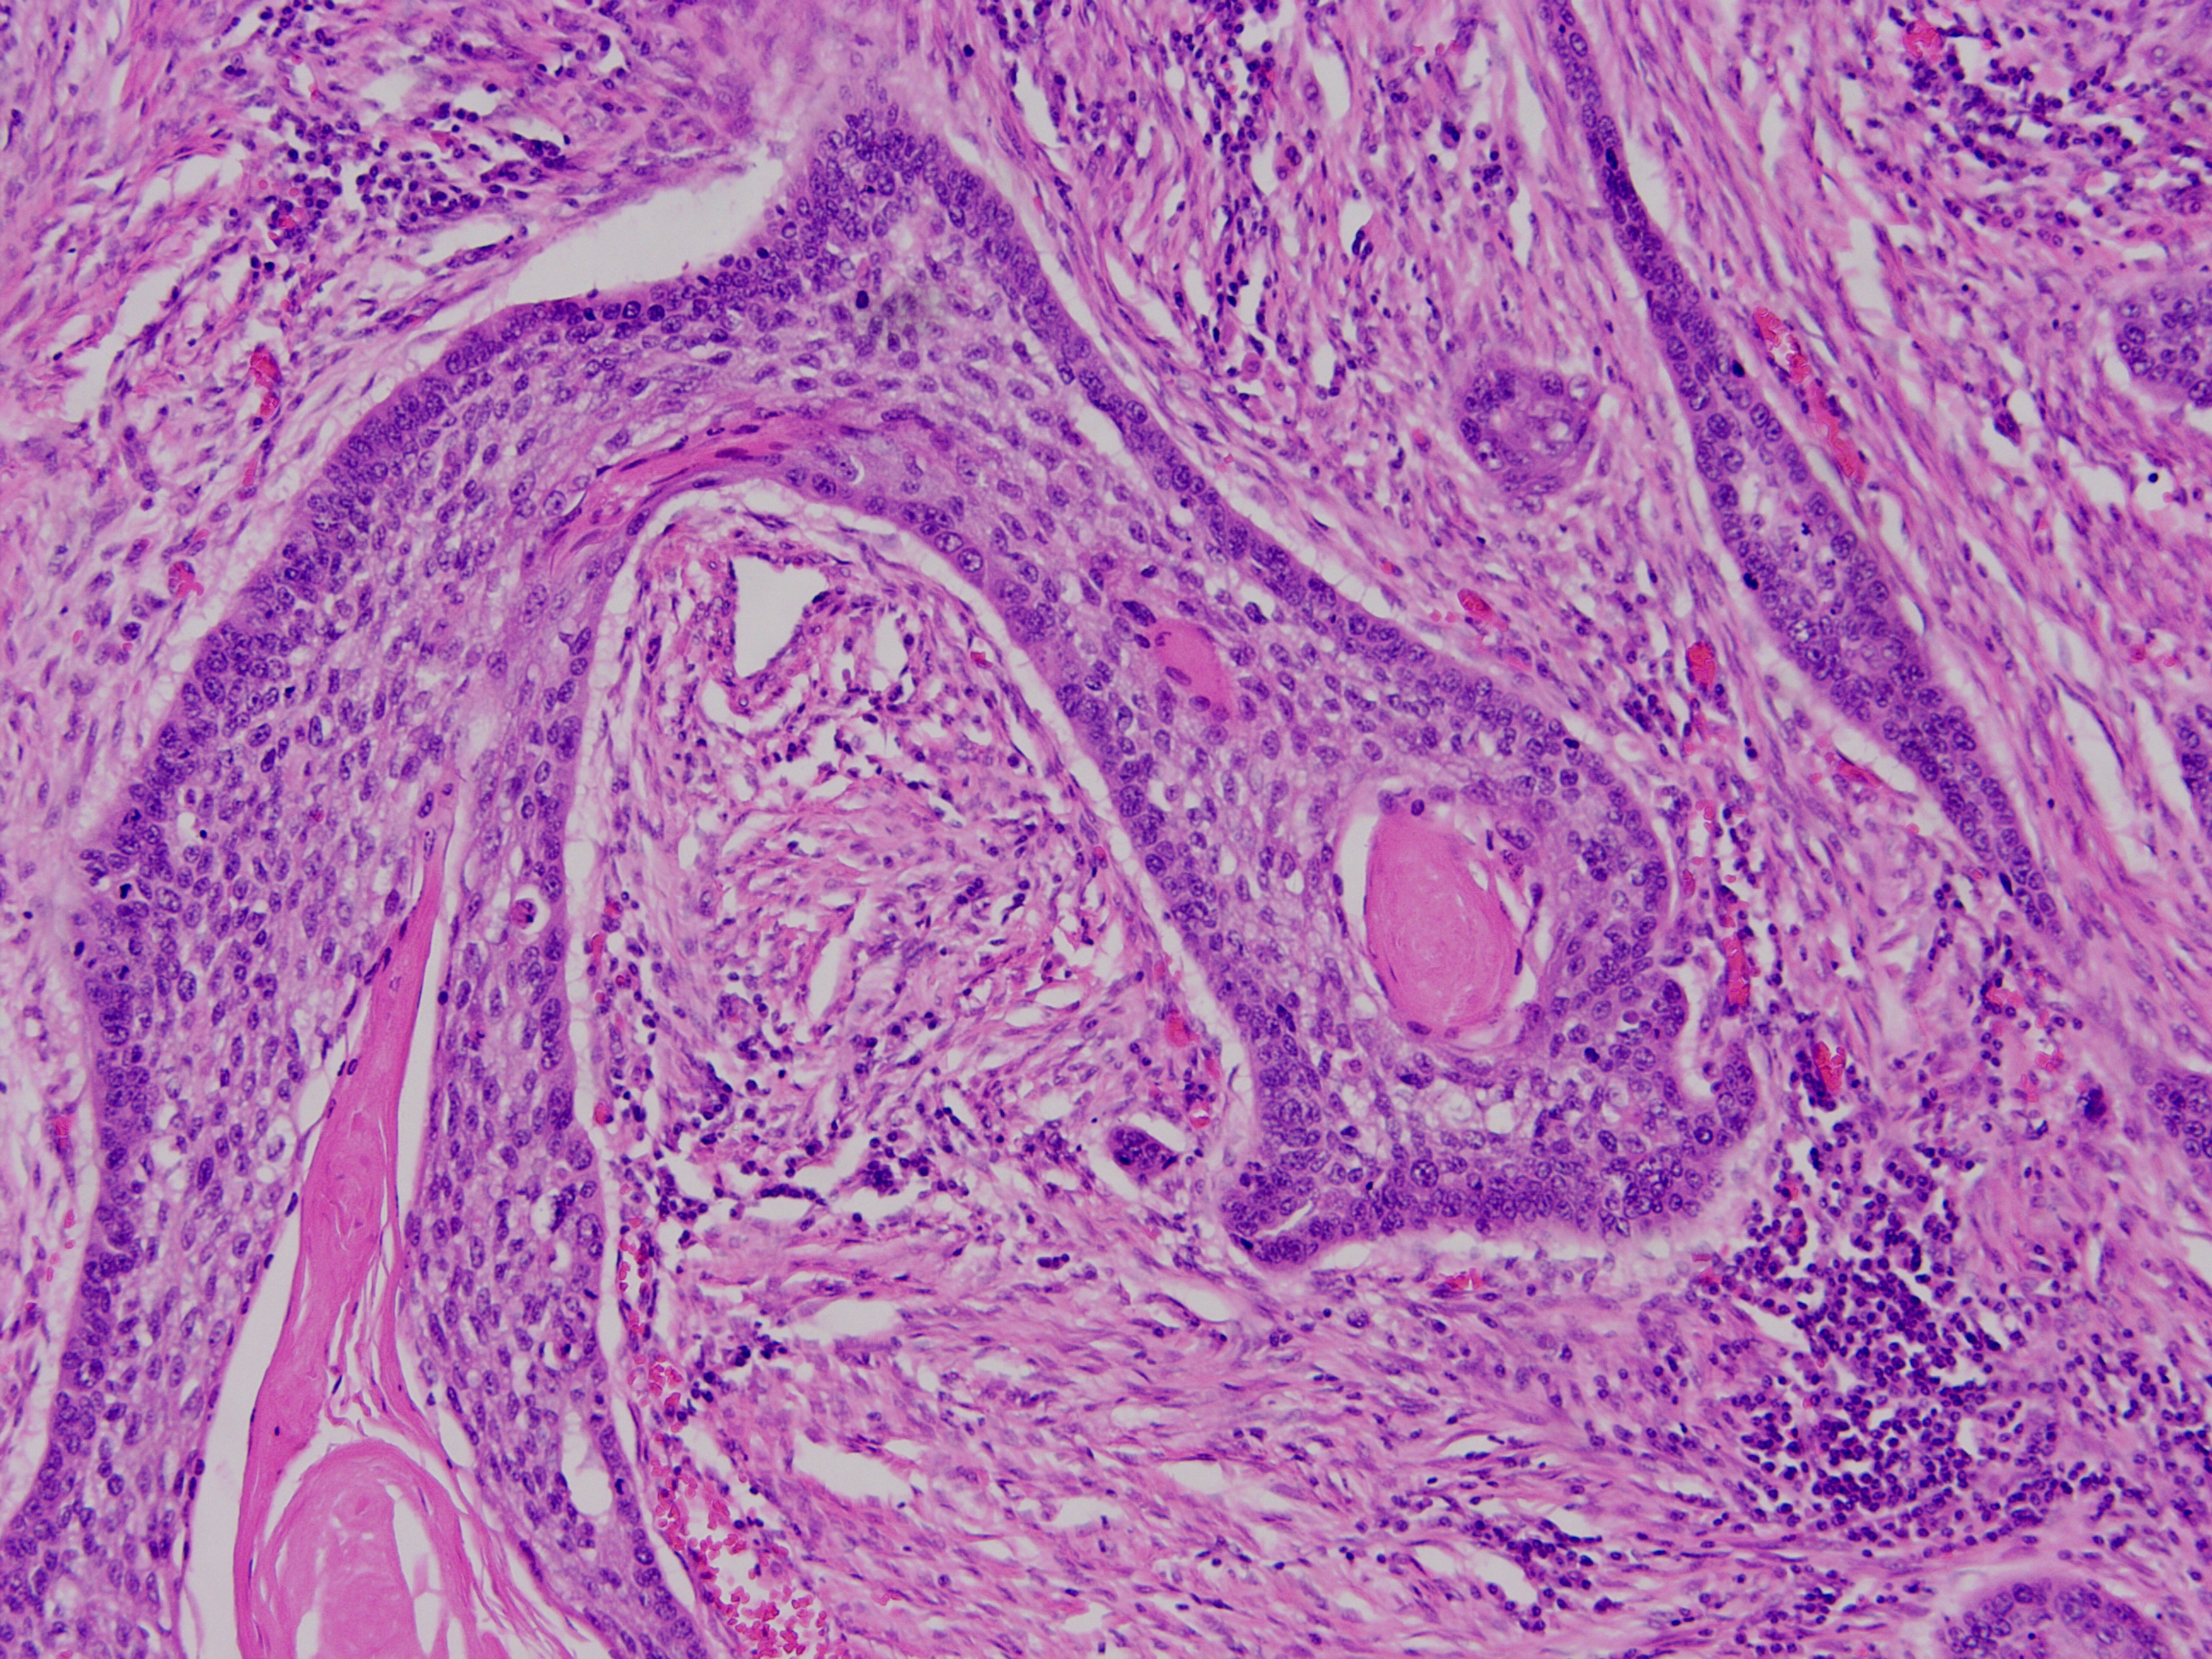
Above: 10× objective.
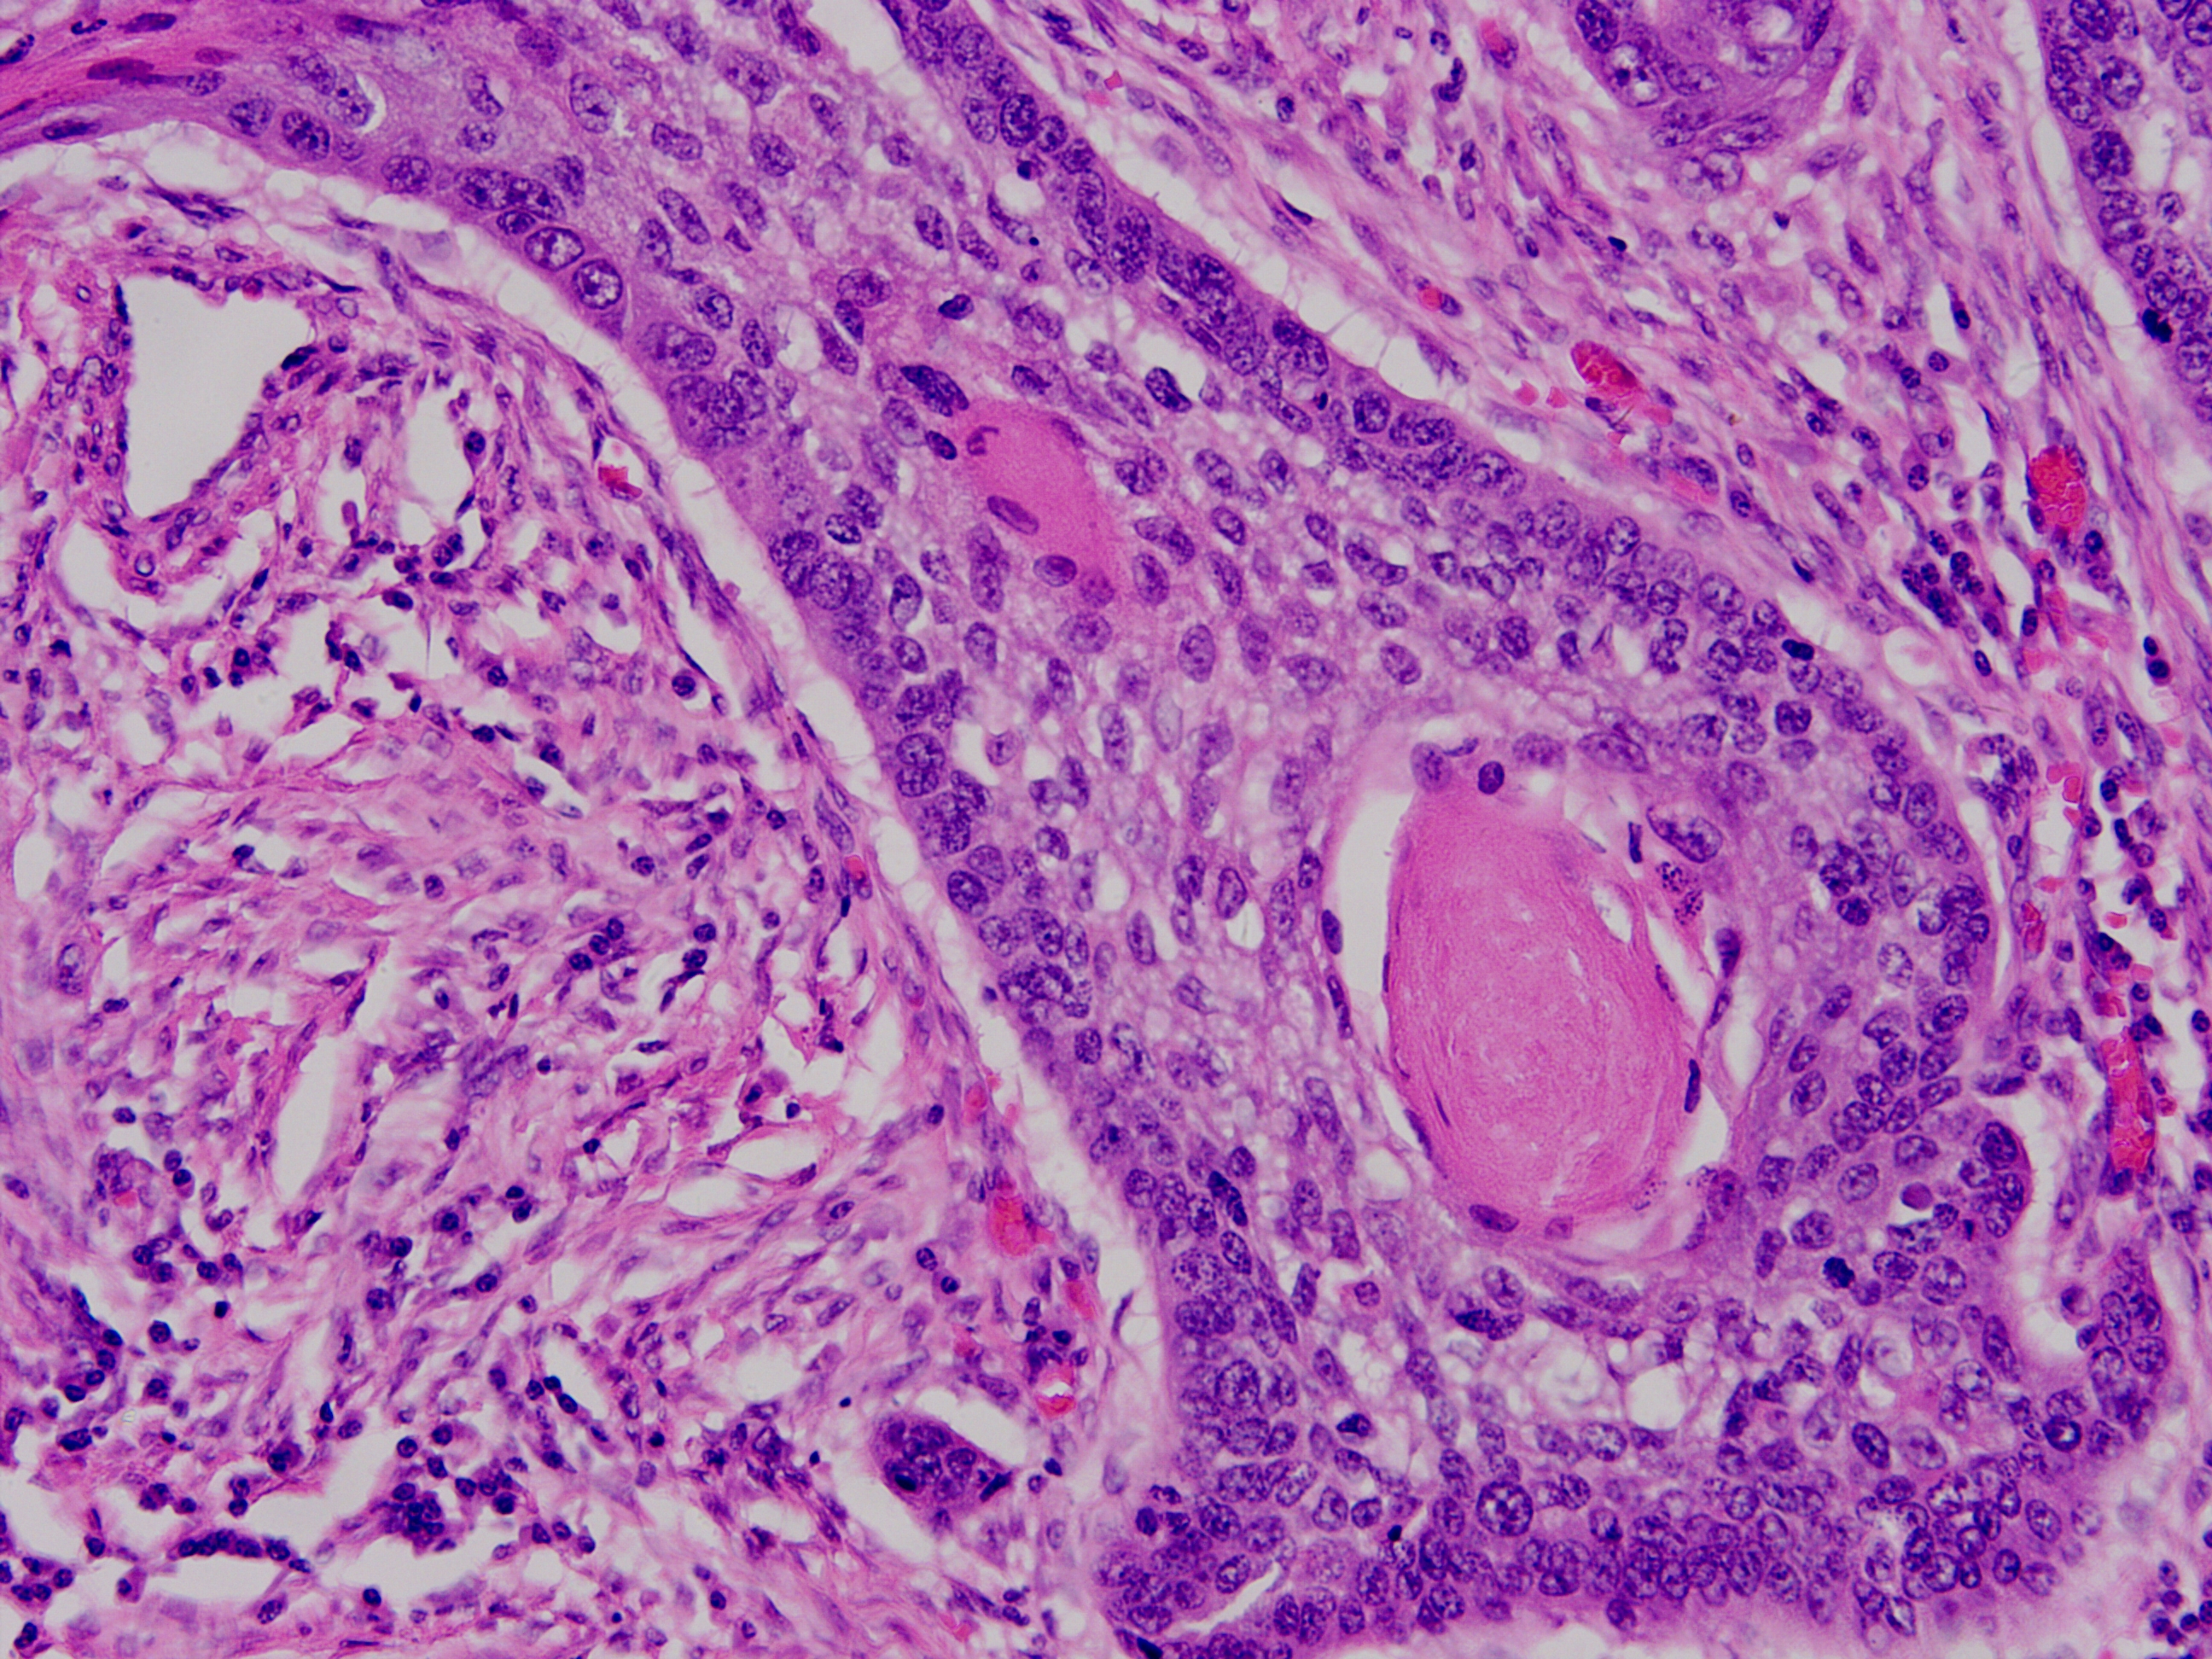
Above: 20× objective.
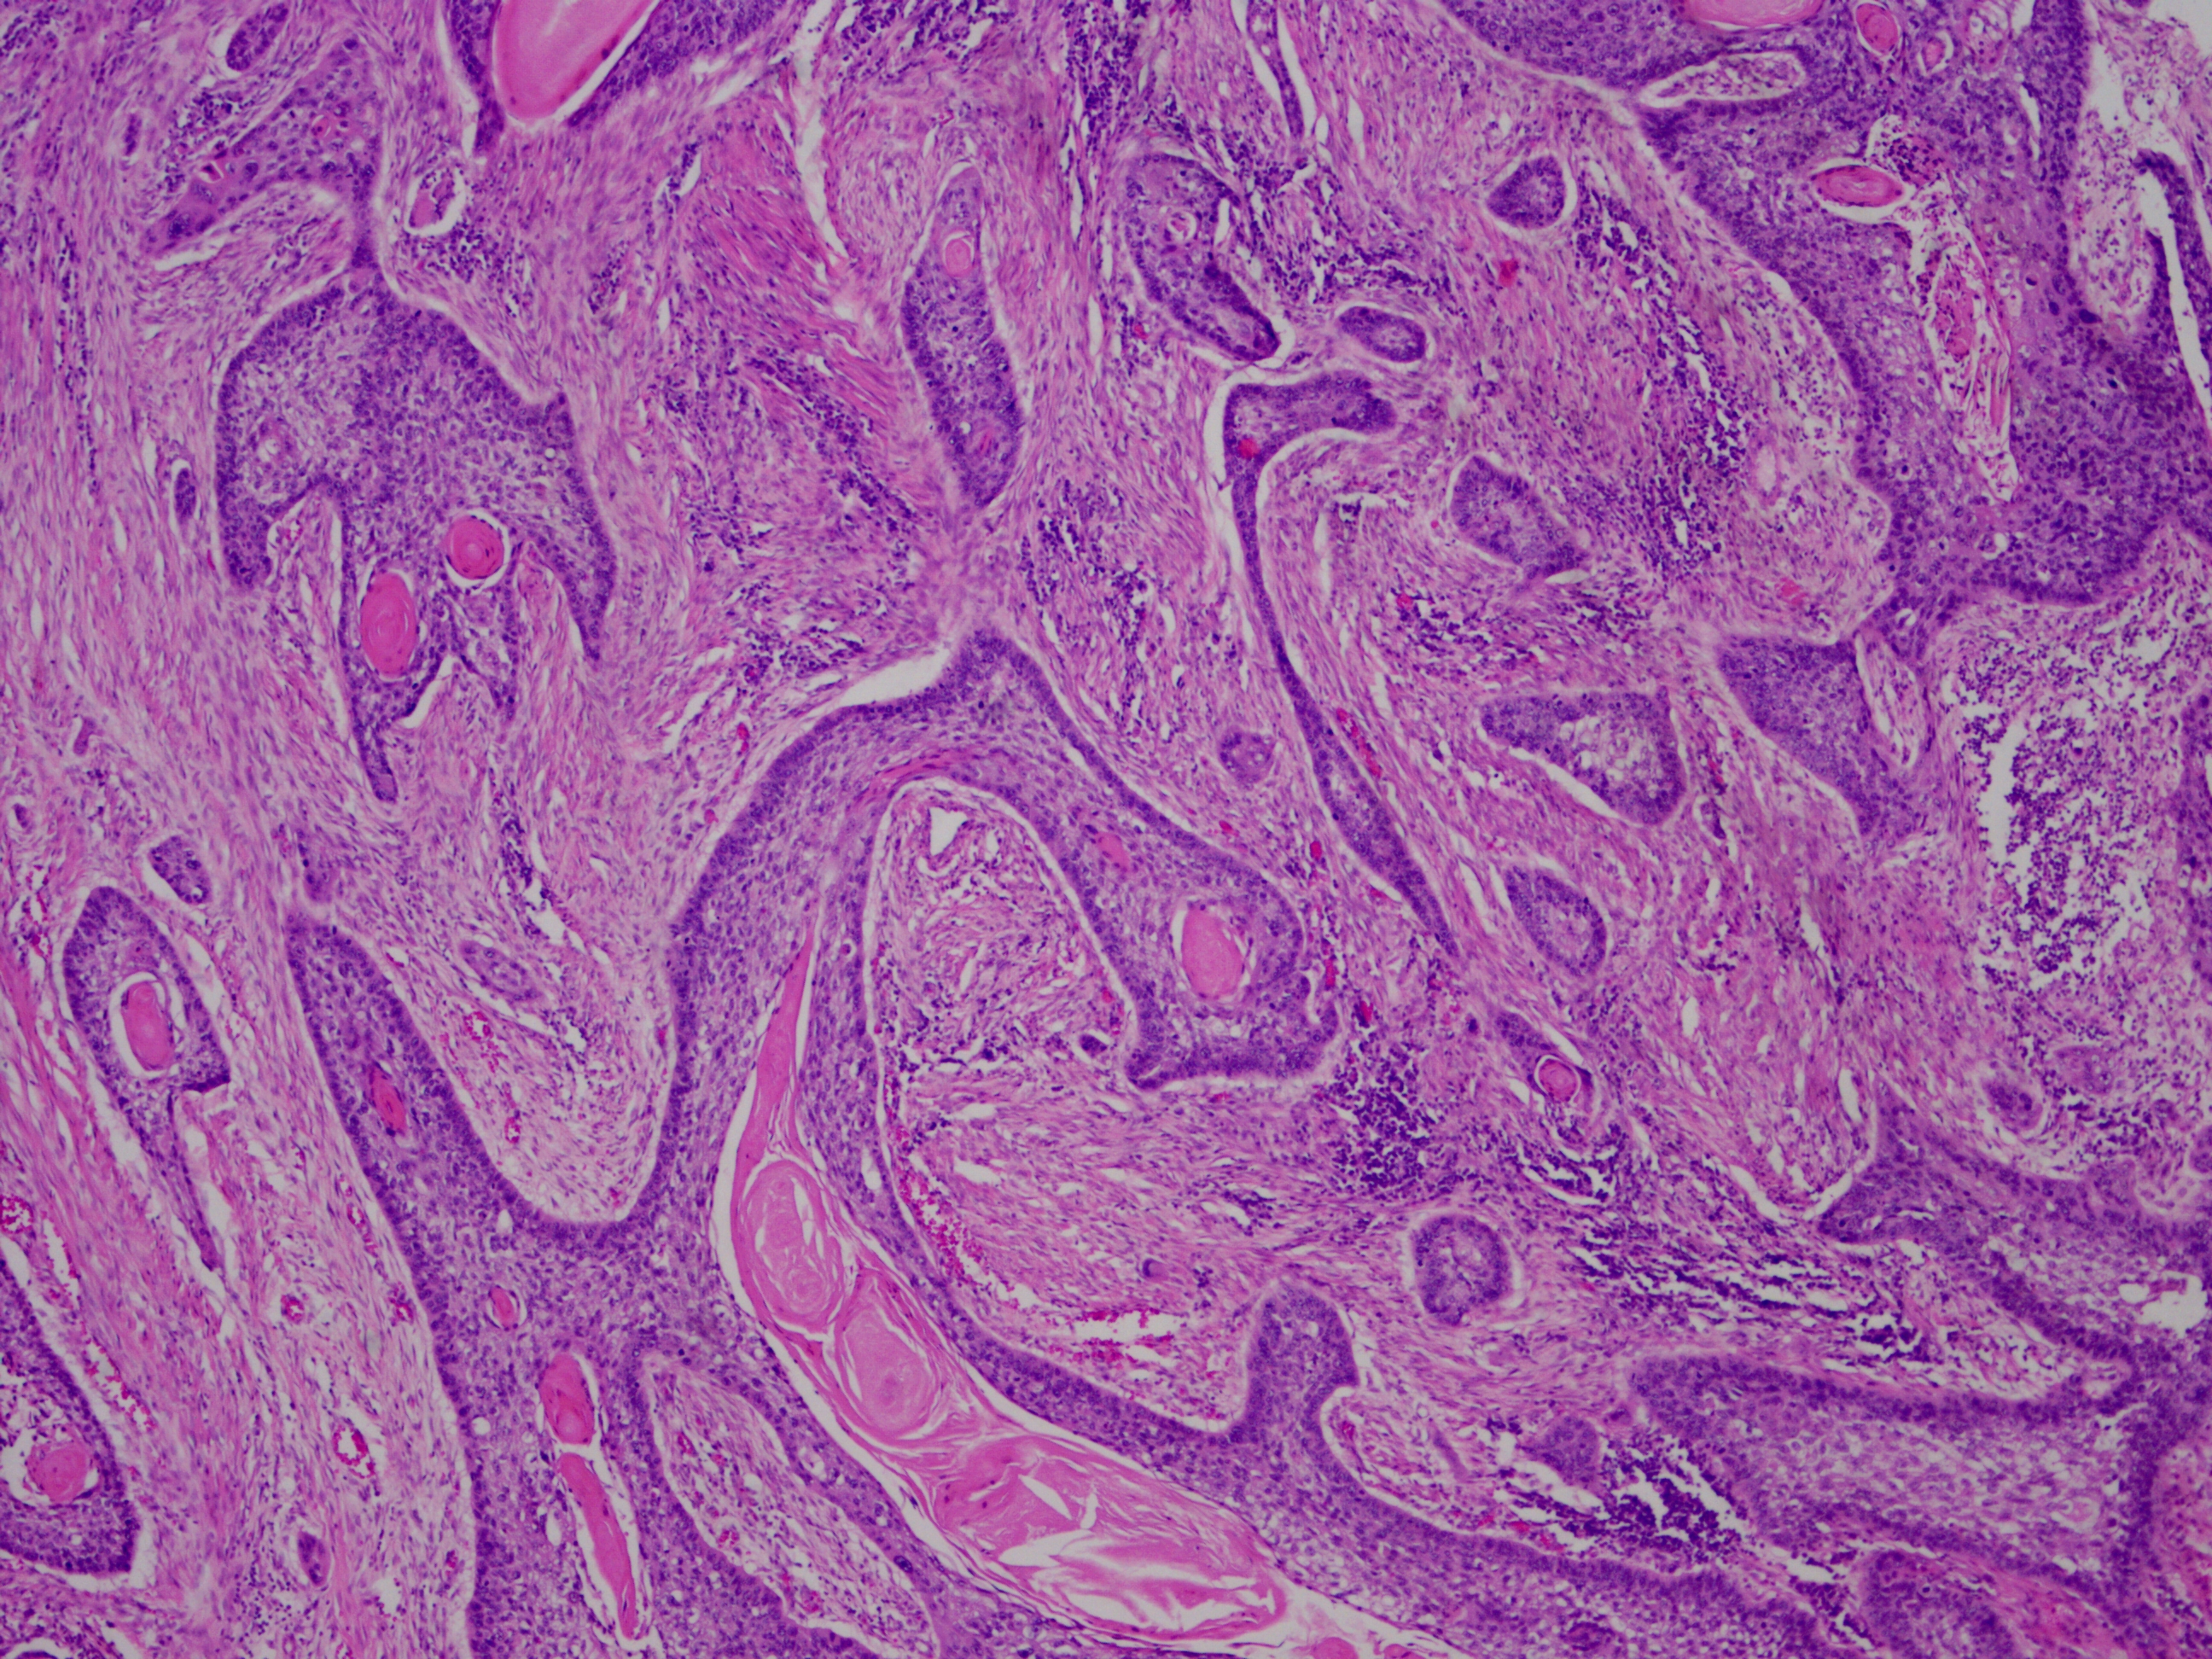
Above: 4× objective.
Histology of a lesion of the tongue (H&E). The pathologist photographed the central part of the tumor.
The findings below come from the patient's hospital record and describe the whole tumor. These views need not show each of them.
Diagnosis: oral squamous cell carcinoma
Histologic grade: moderately differentiated
Perineural invasion: not noted
Intravascular tumor emboli: not noted
Metastasis to head and neck lymph nodes: not noted
Resection margin: negative